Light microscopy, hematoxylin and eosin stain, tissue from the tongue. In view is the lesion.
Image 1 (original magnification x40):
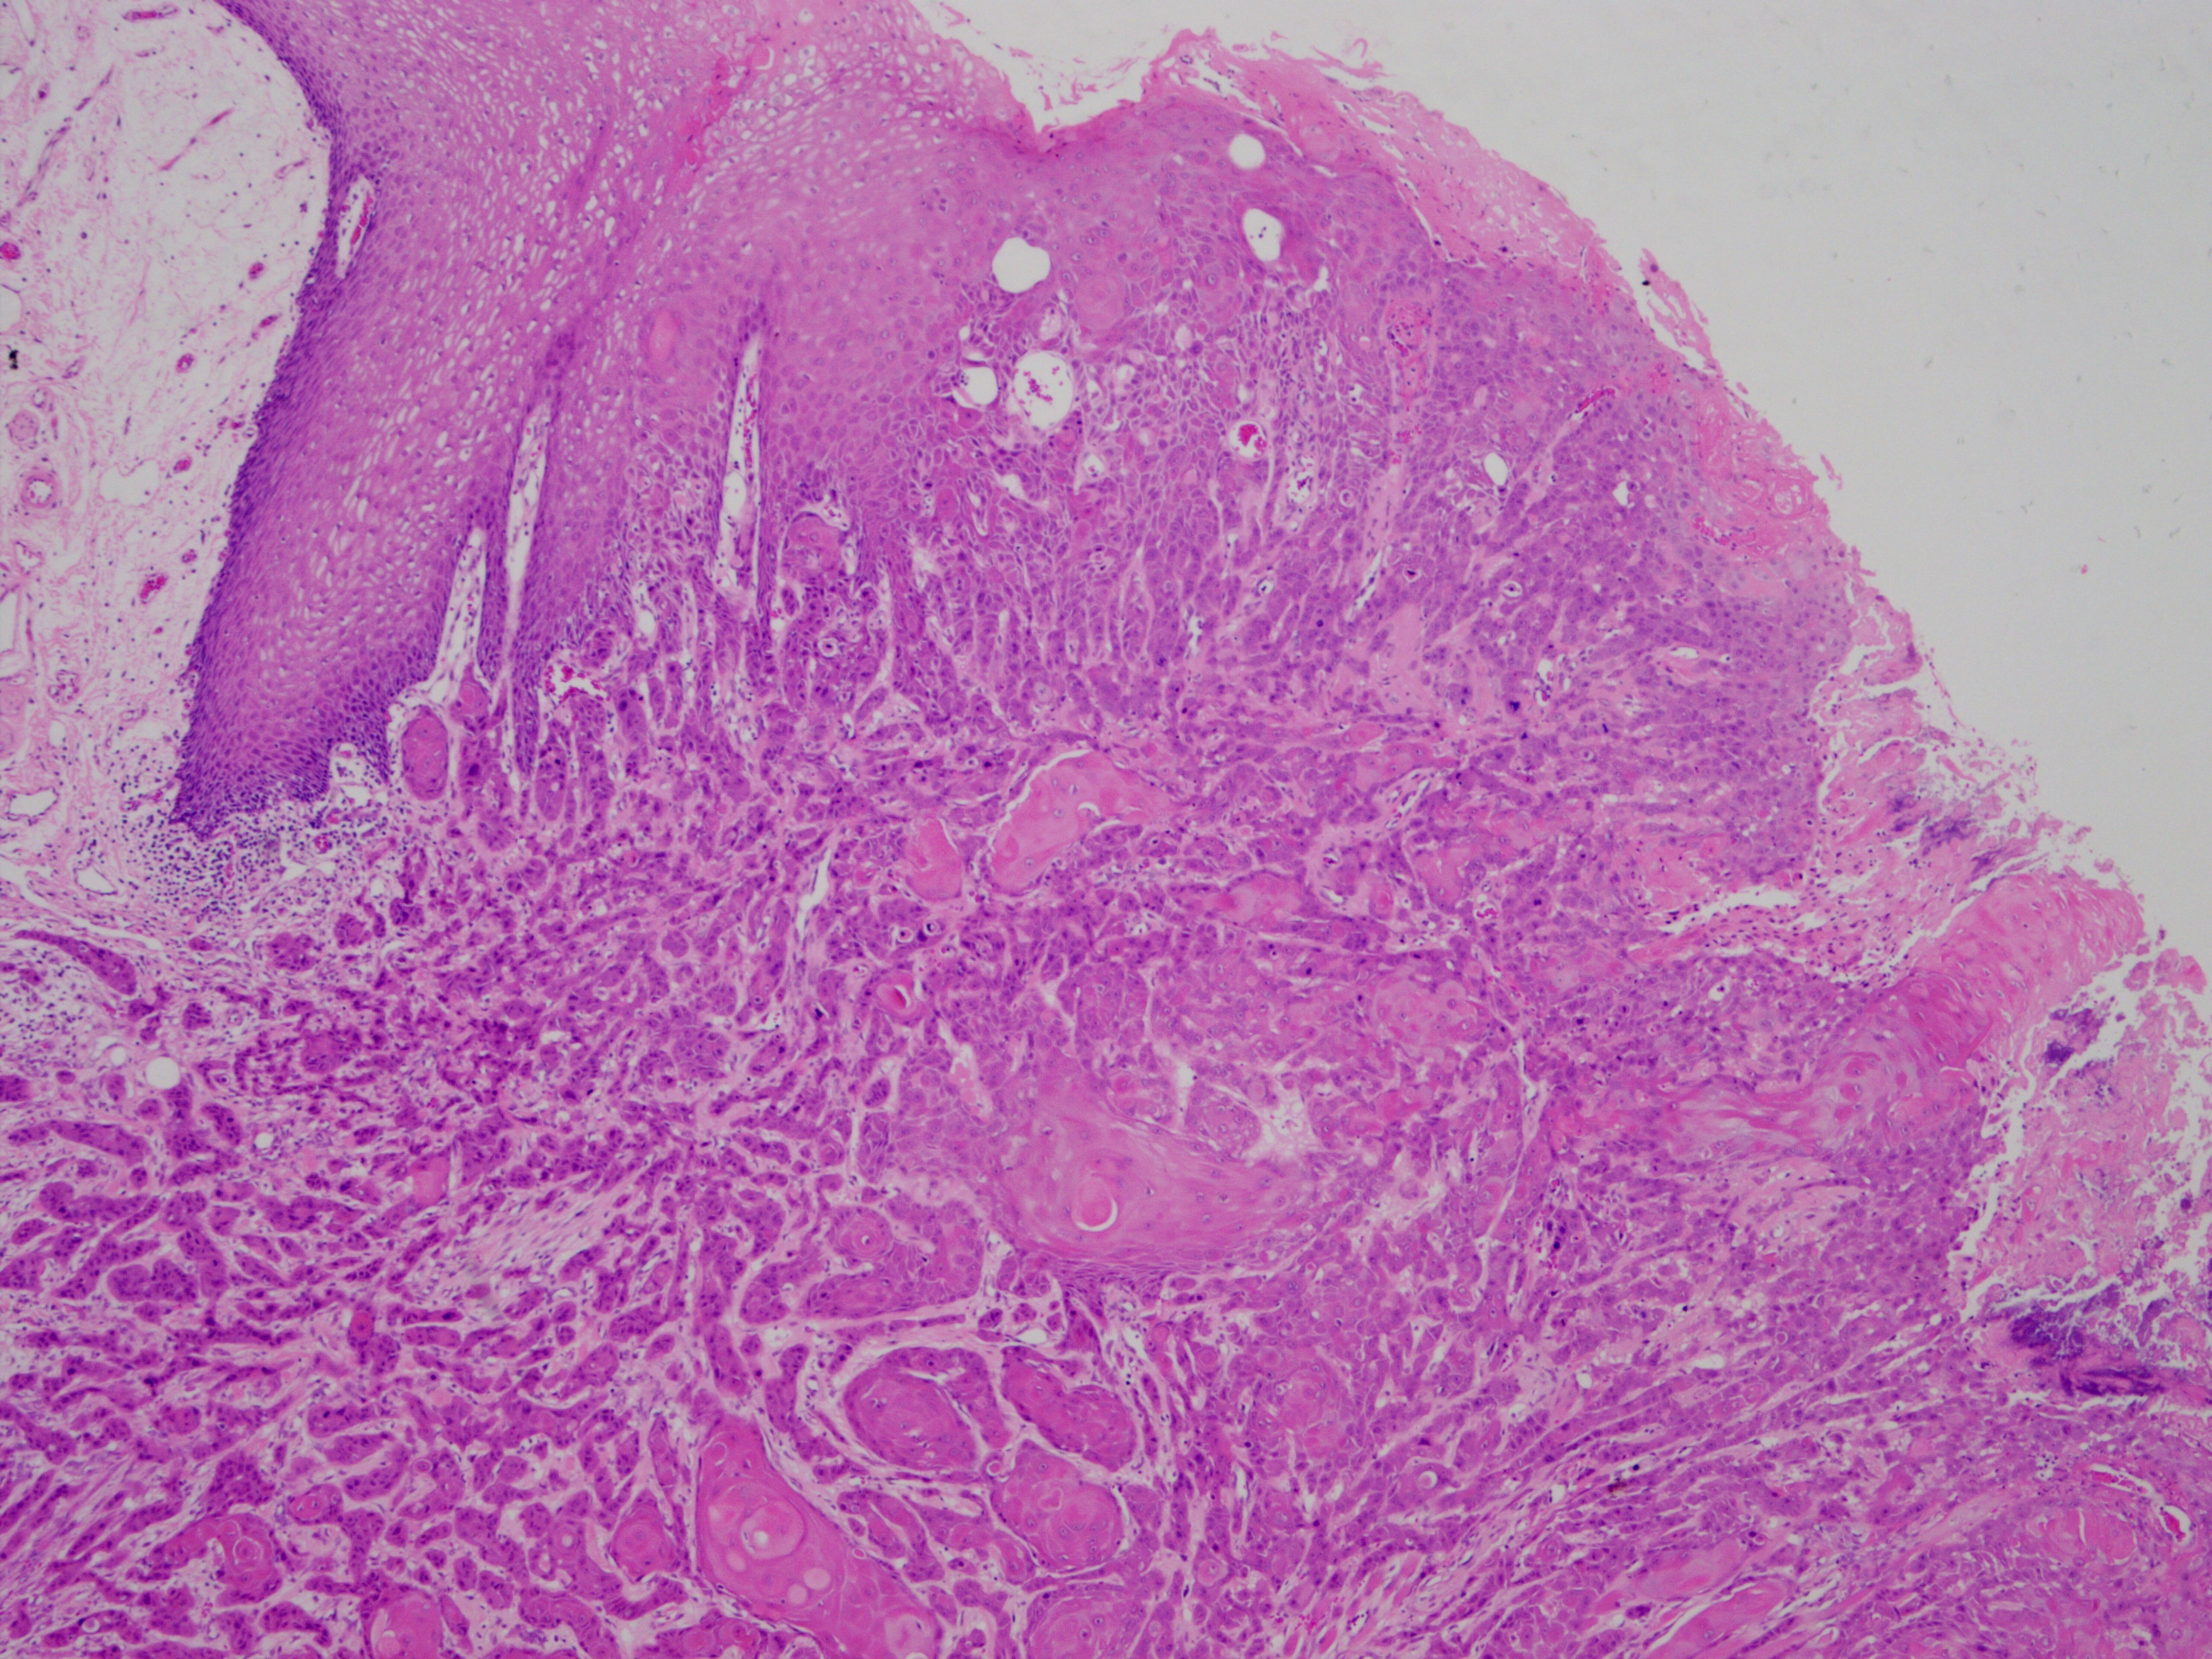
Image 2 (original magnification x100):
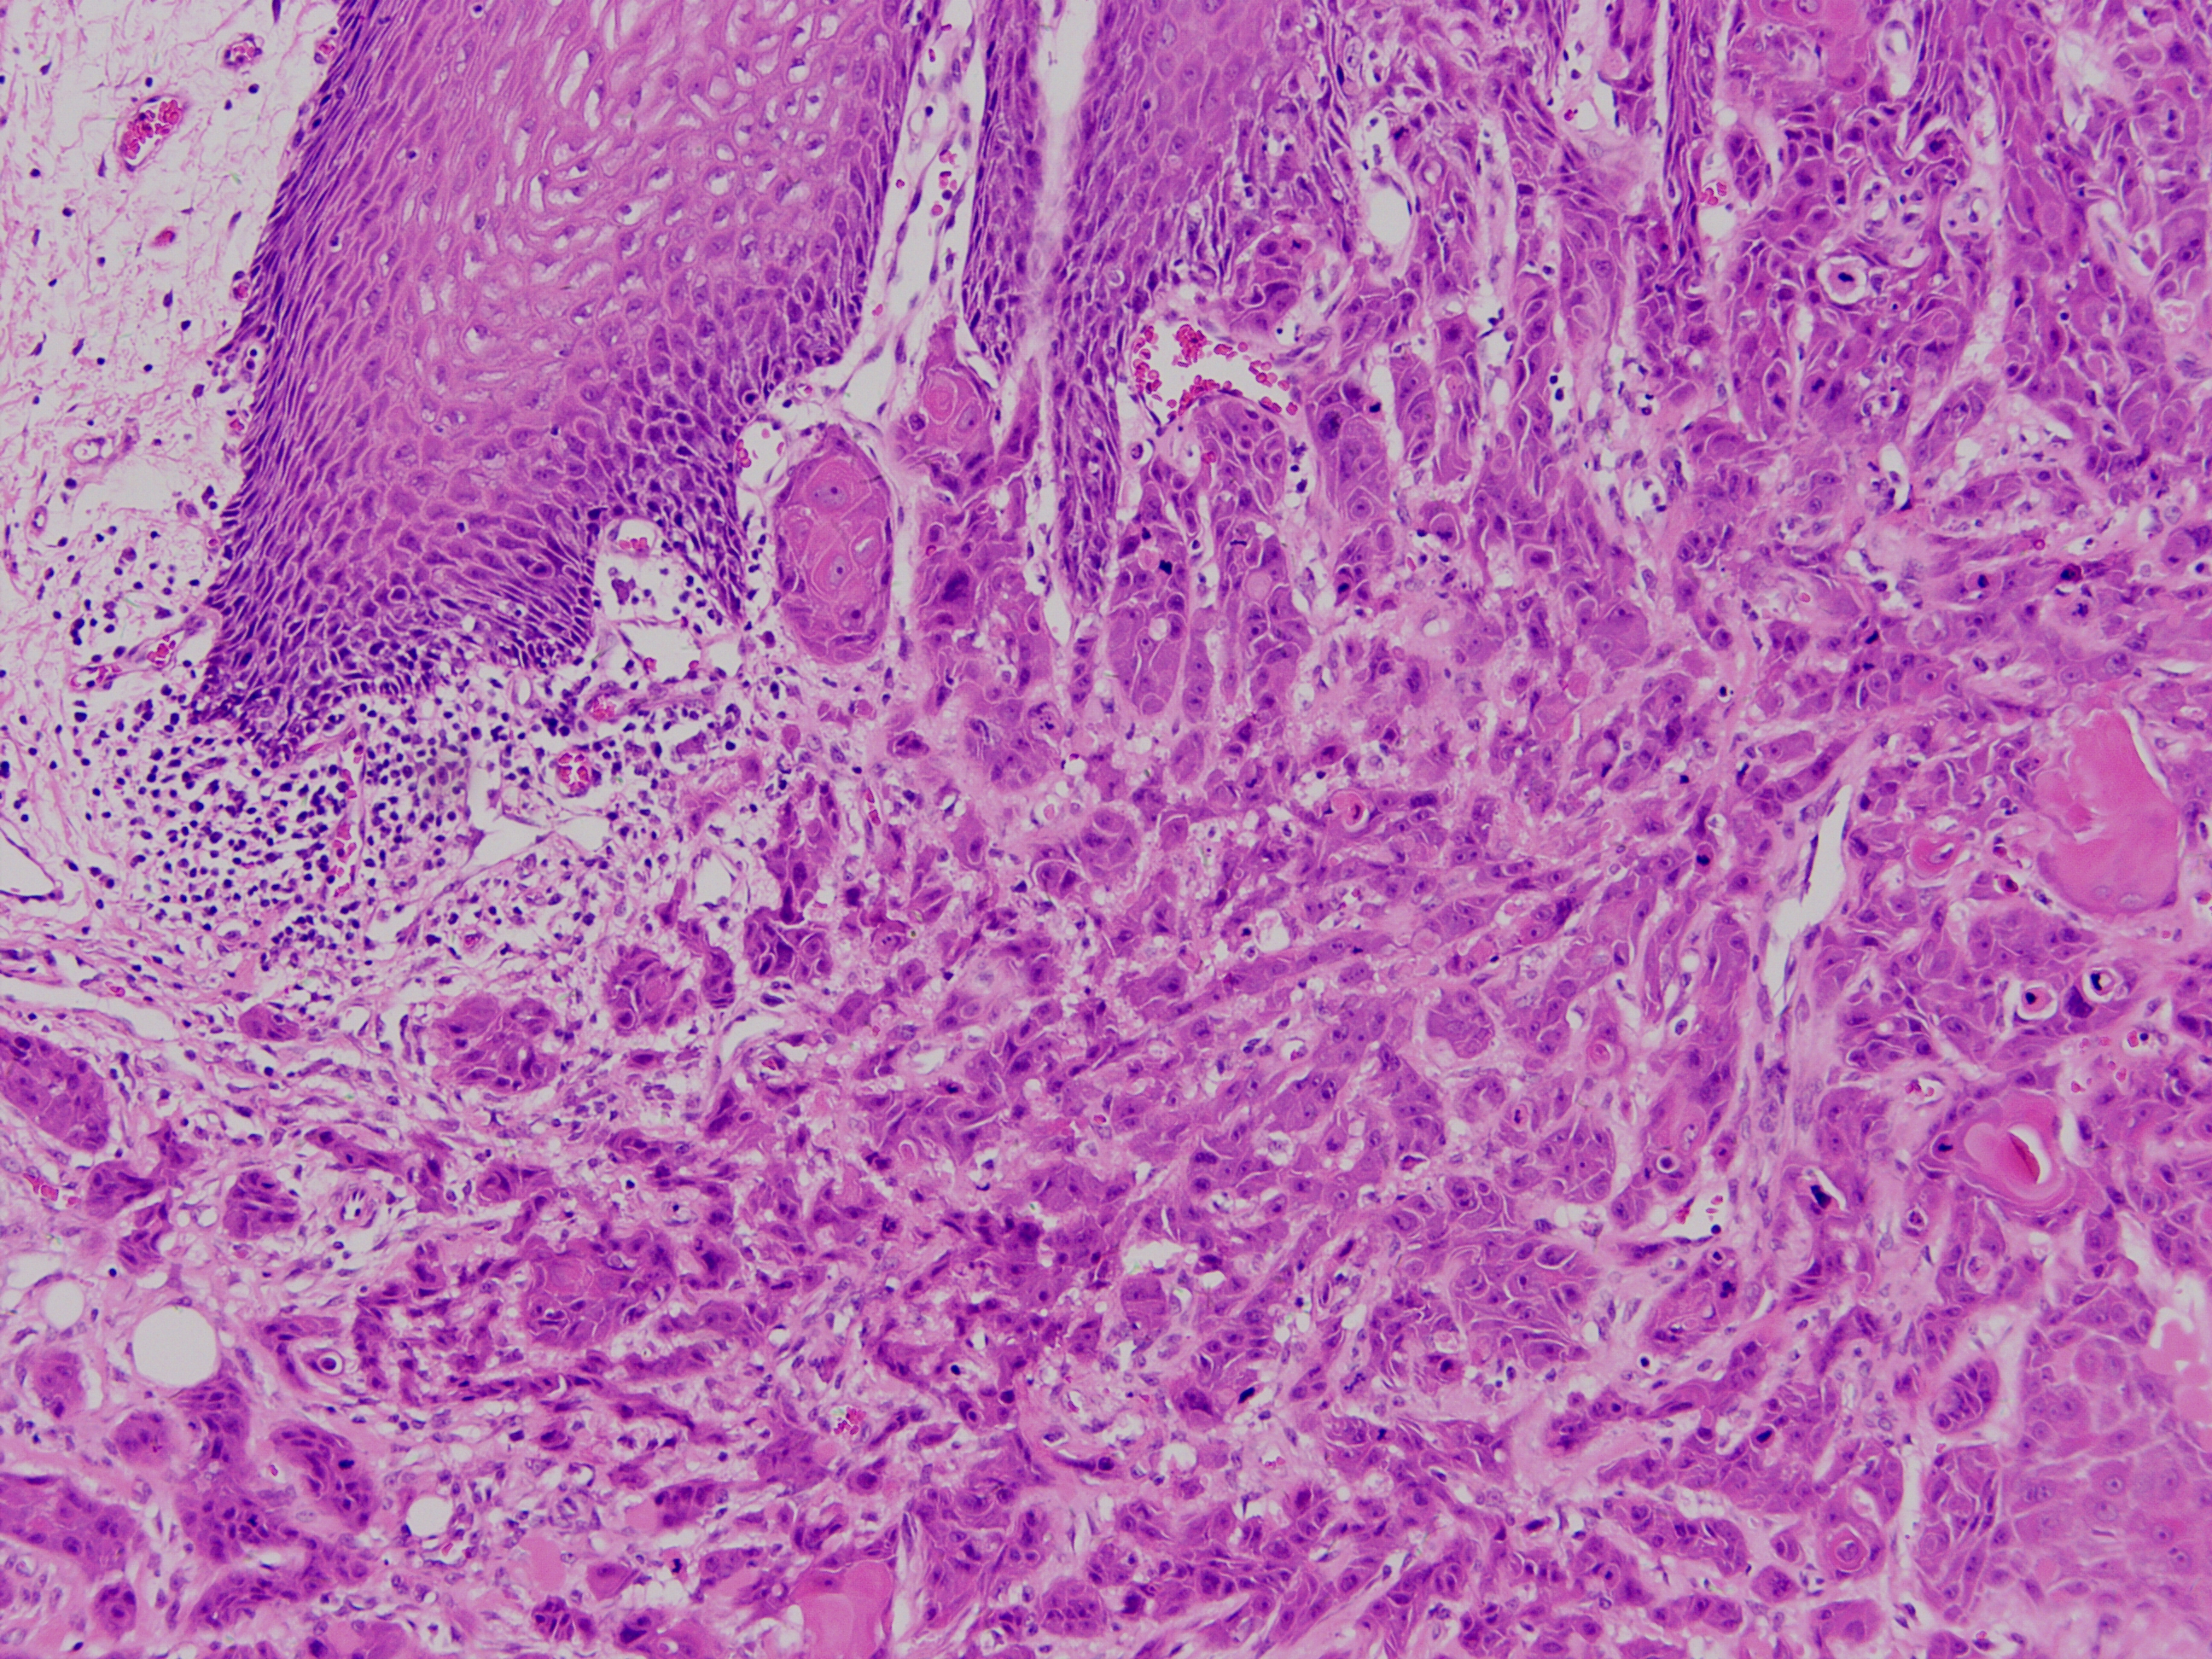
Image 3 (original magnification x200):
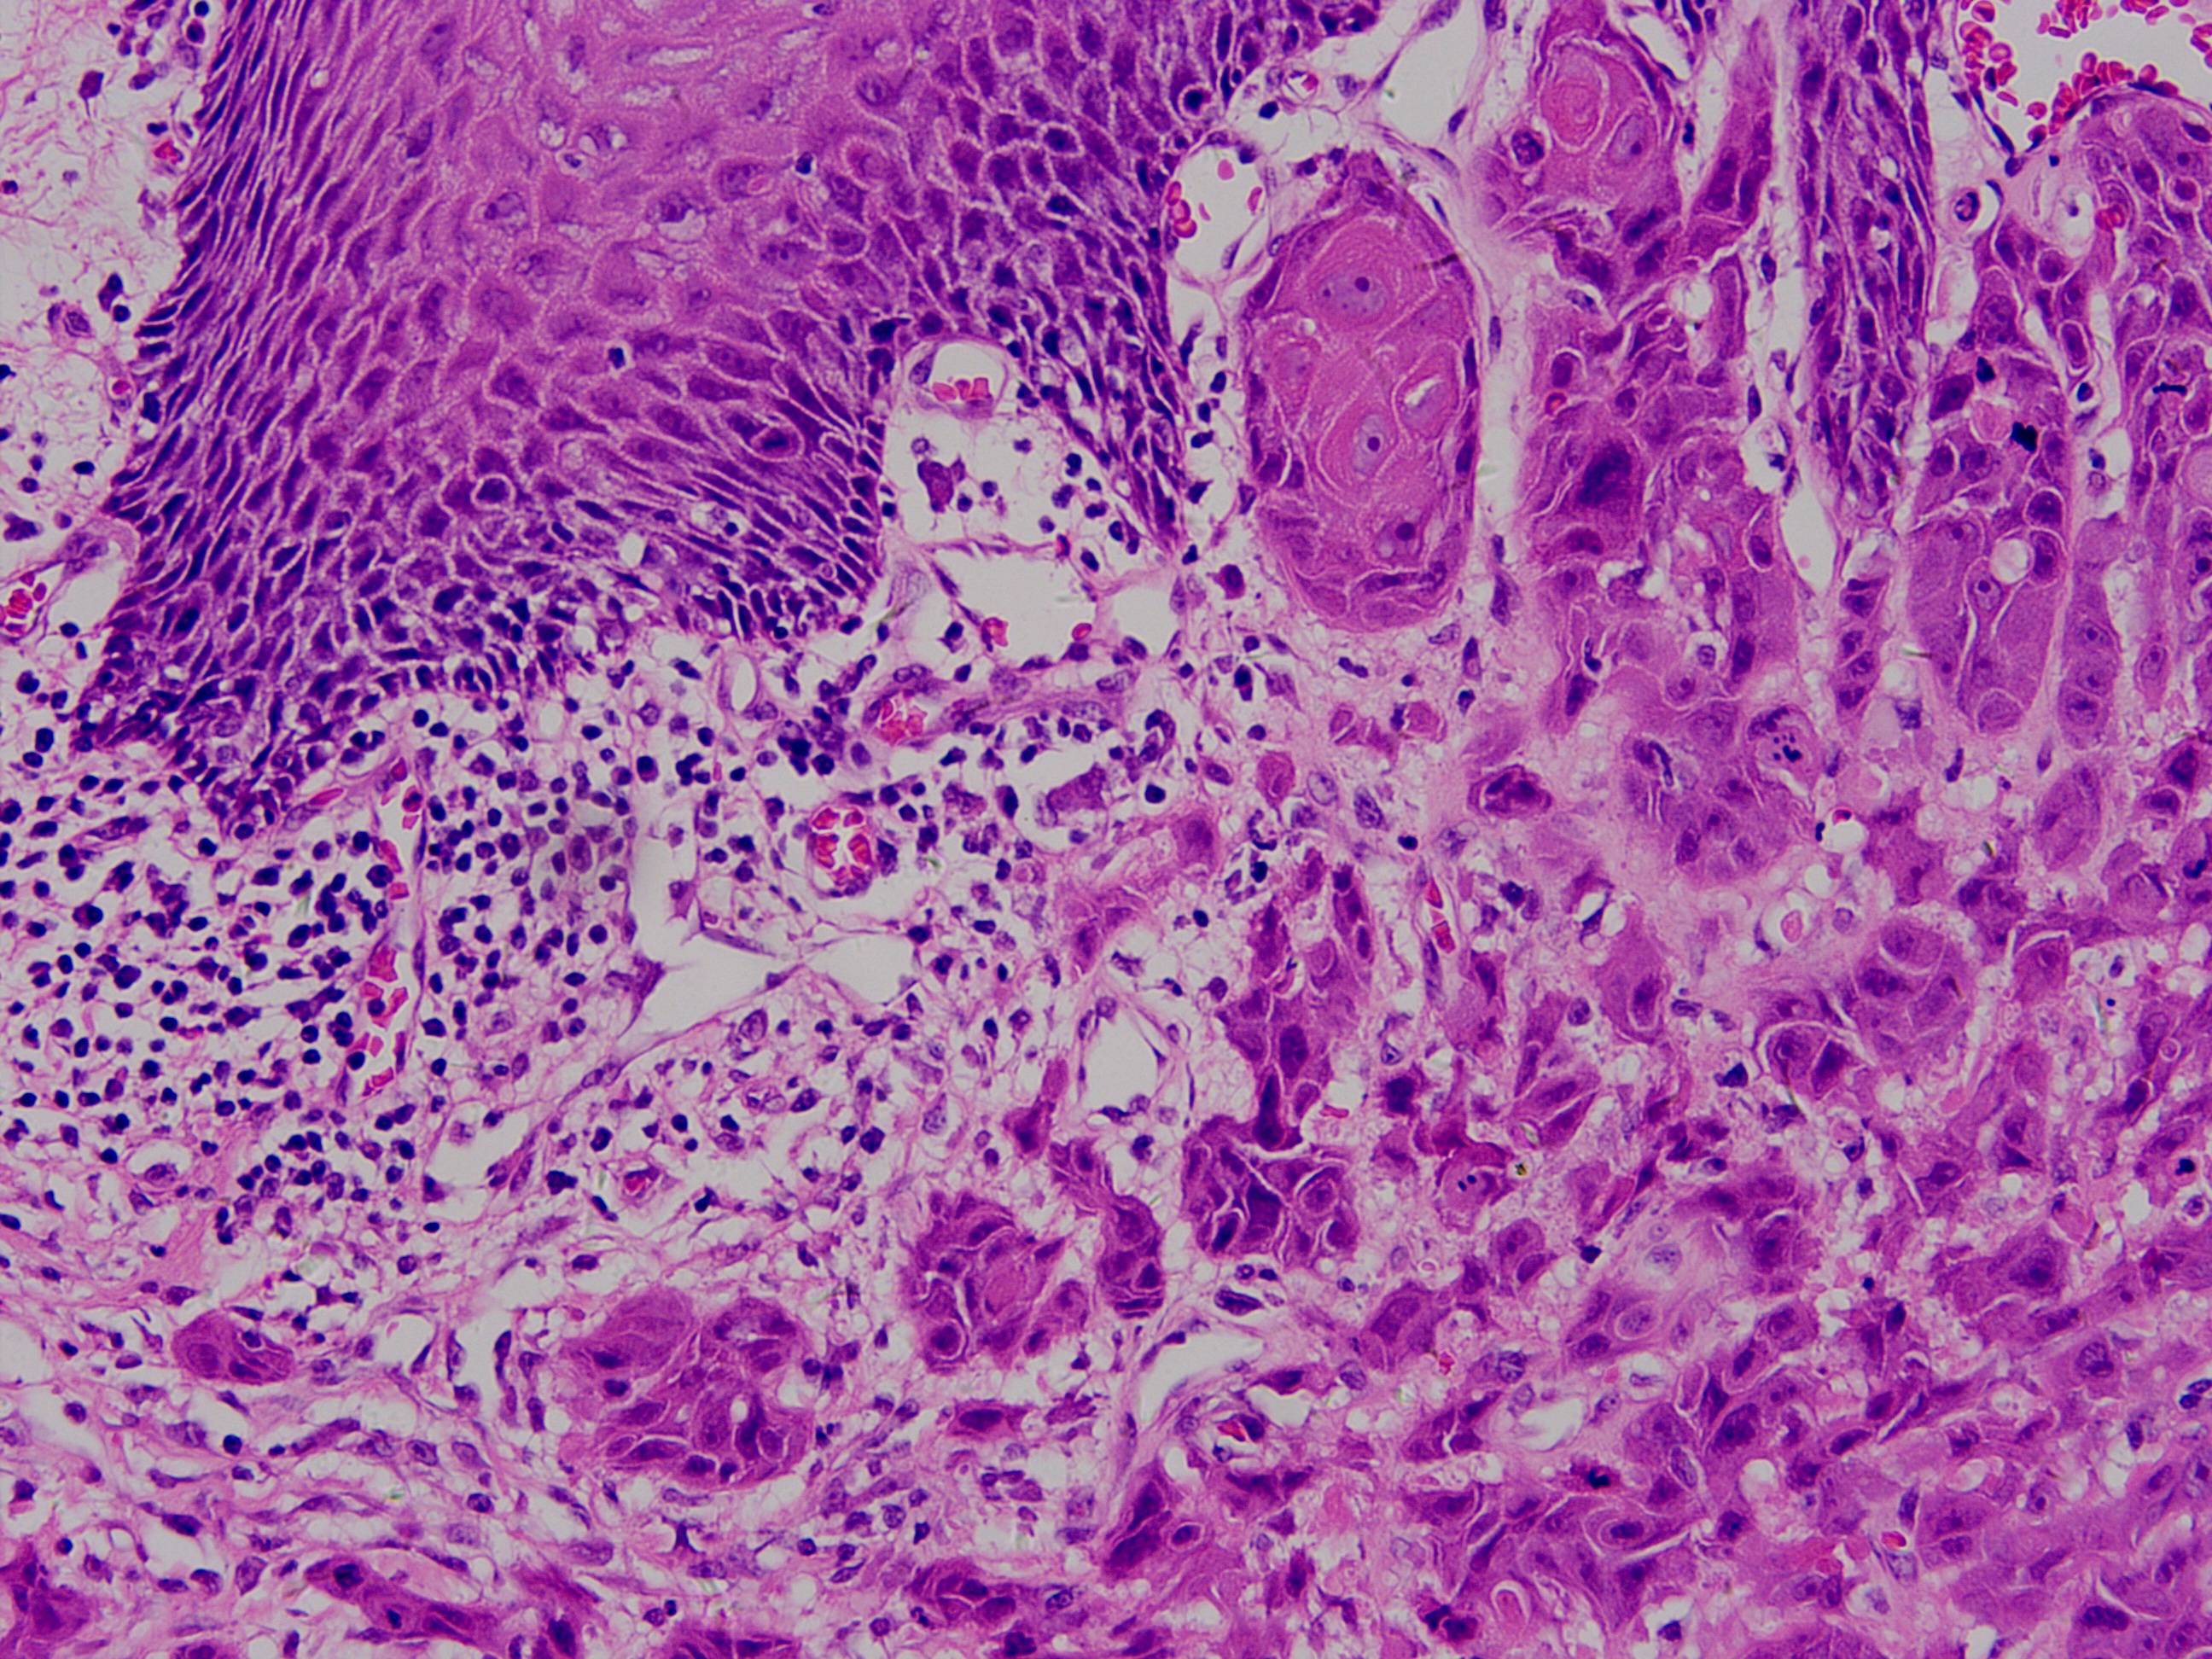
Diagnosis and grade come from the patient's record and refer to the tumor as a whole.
The tumor was diagnosed as oral squamous cell carcinoma, well differentiated.